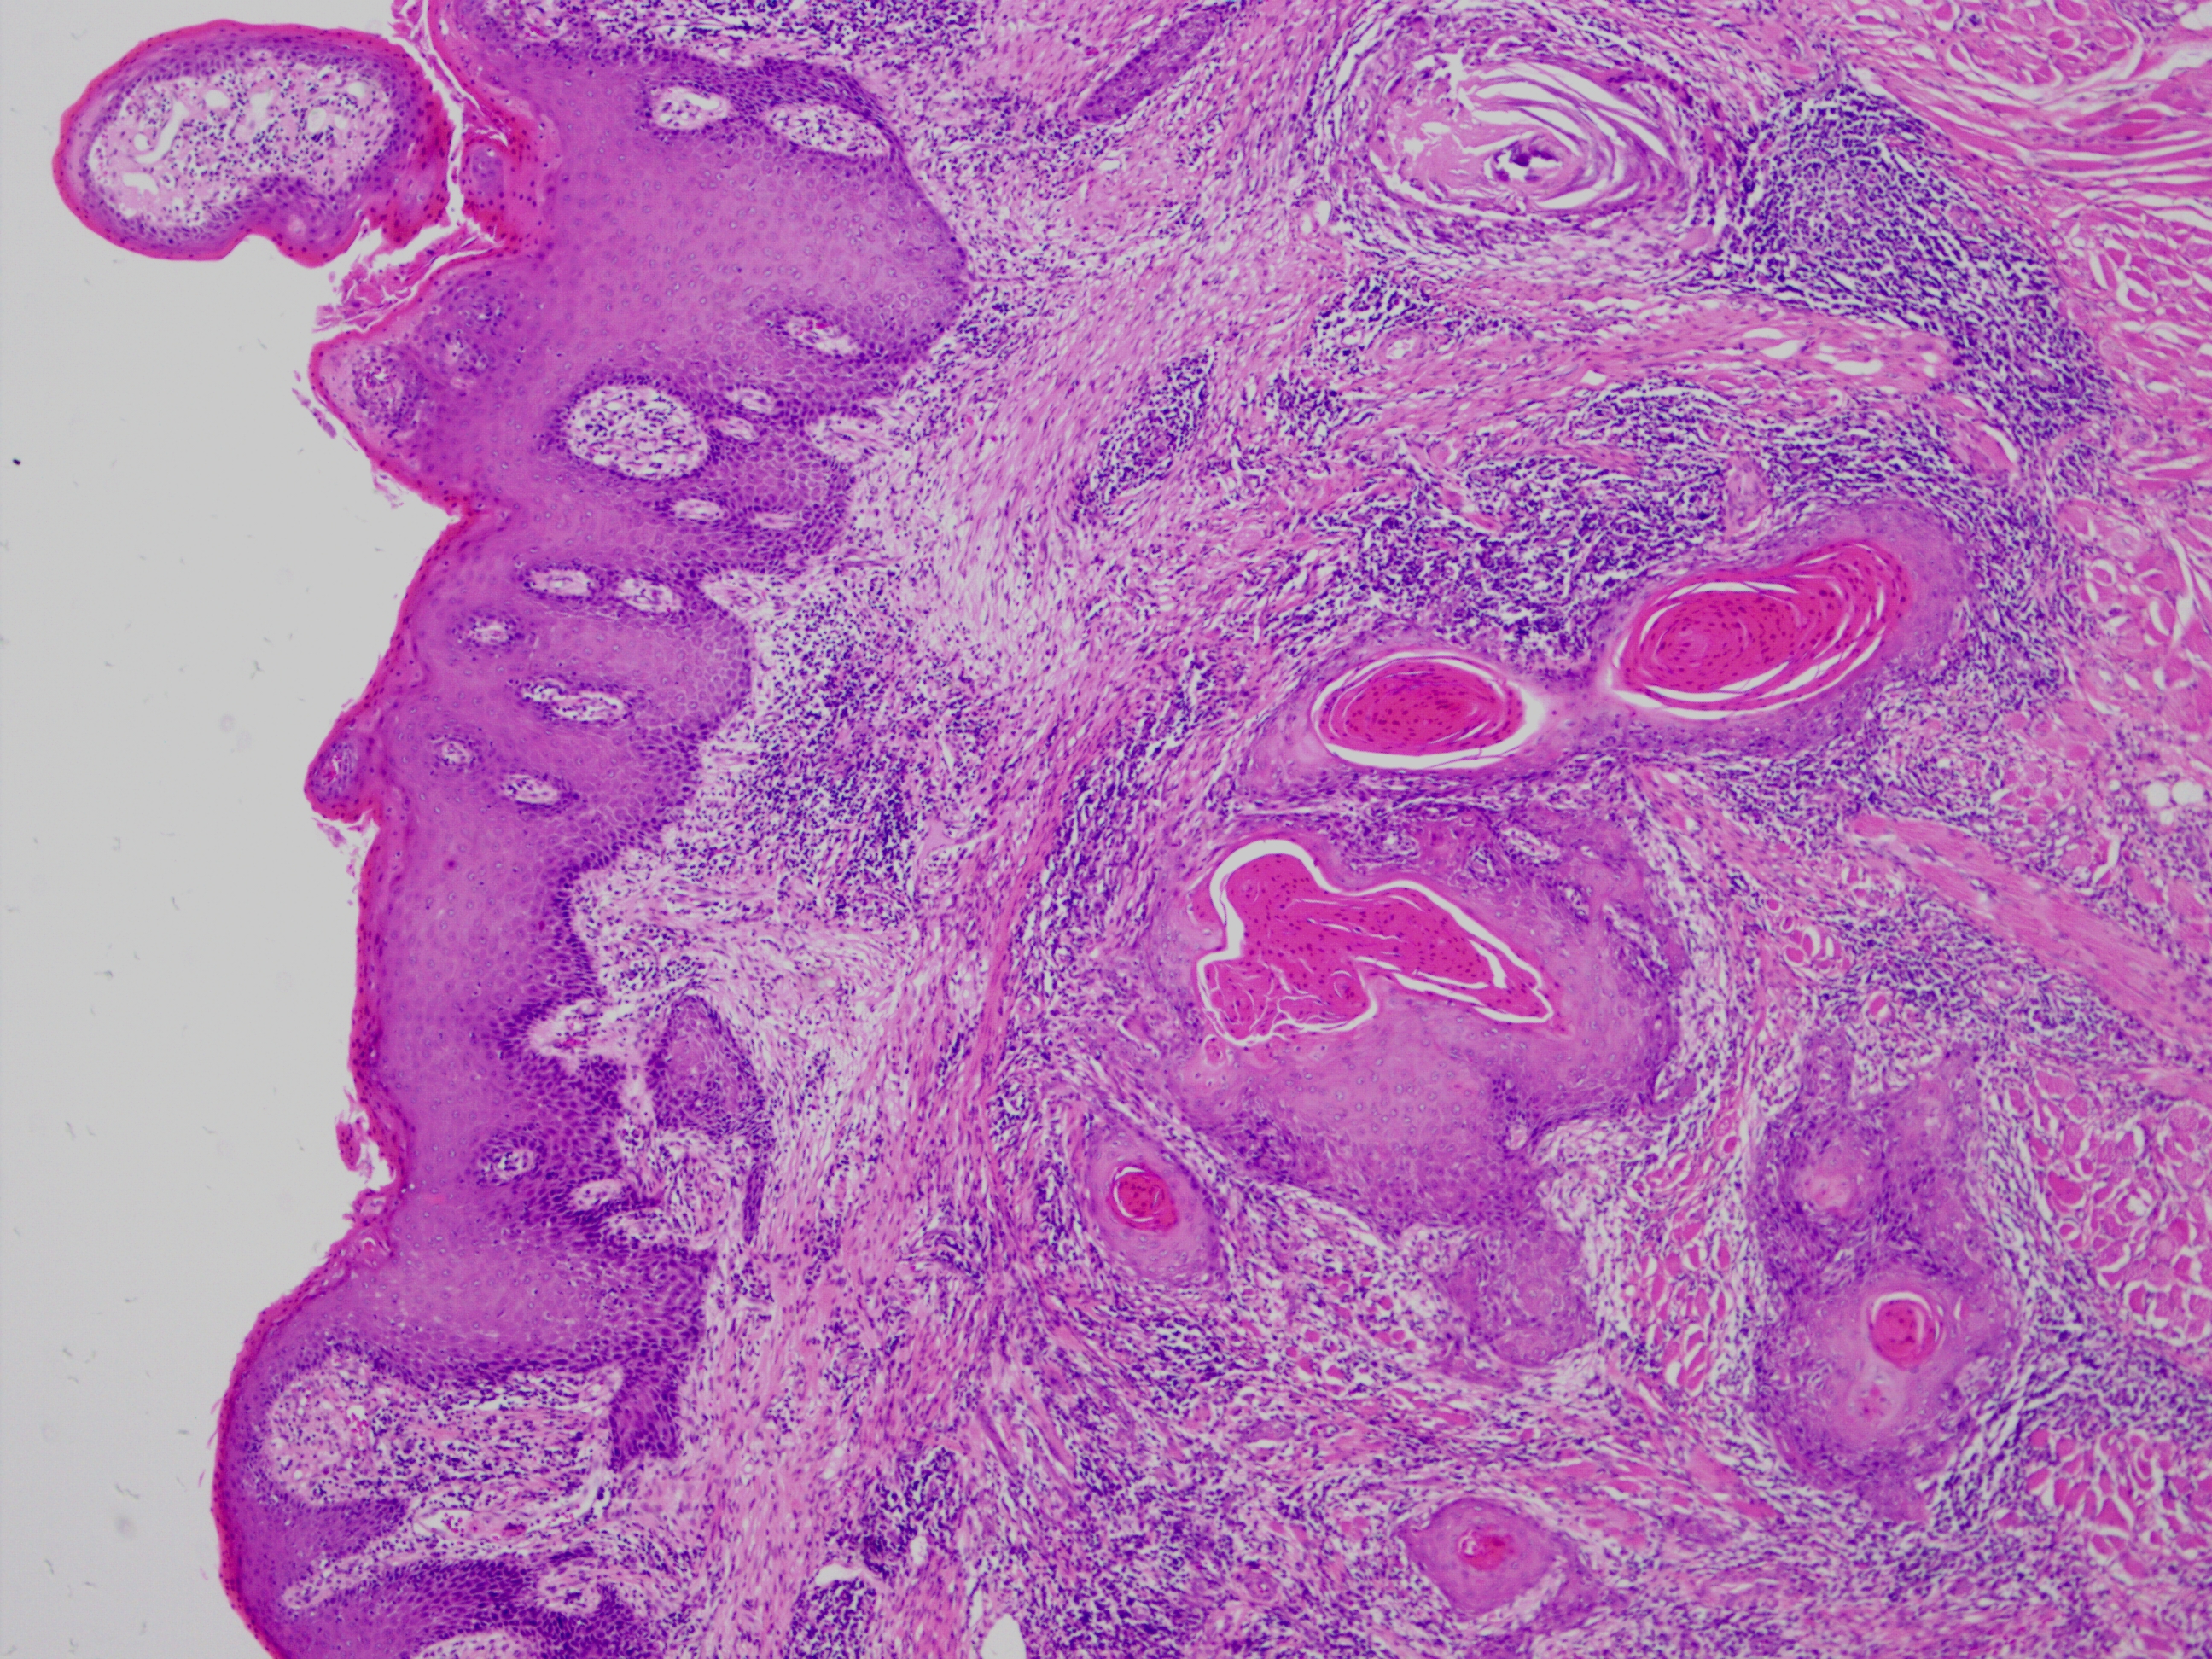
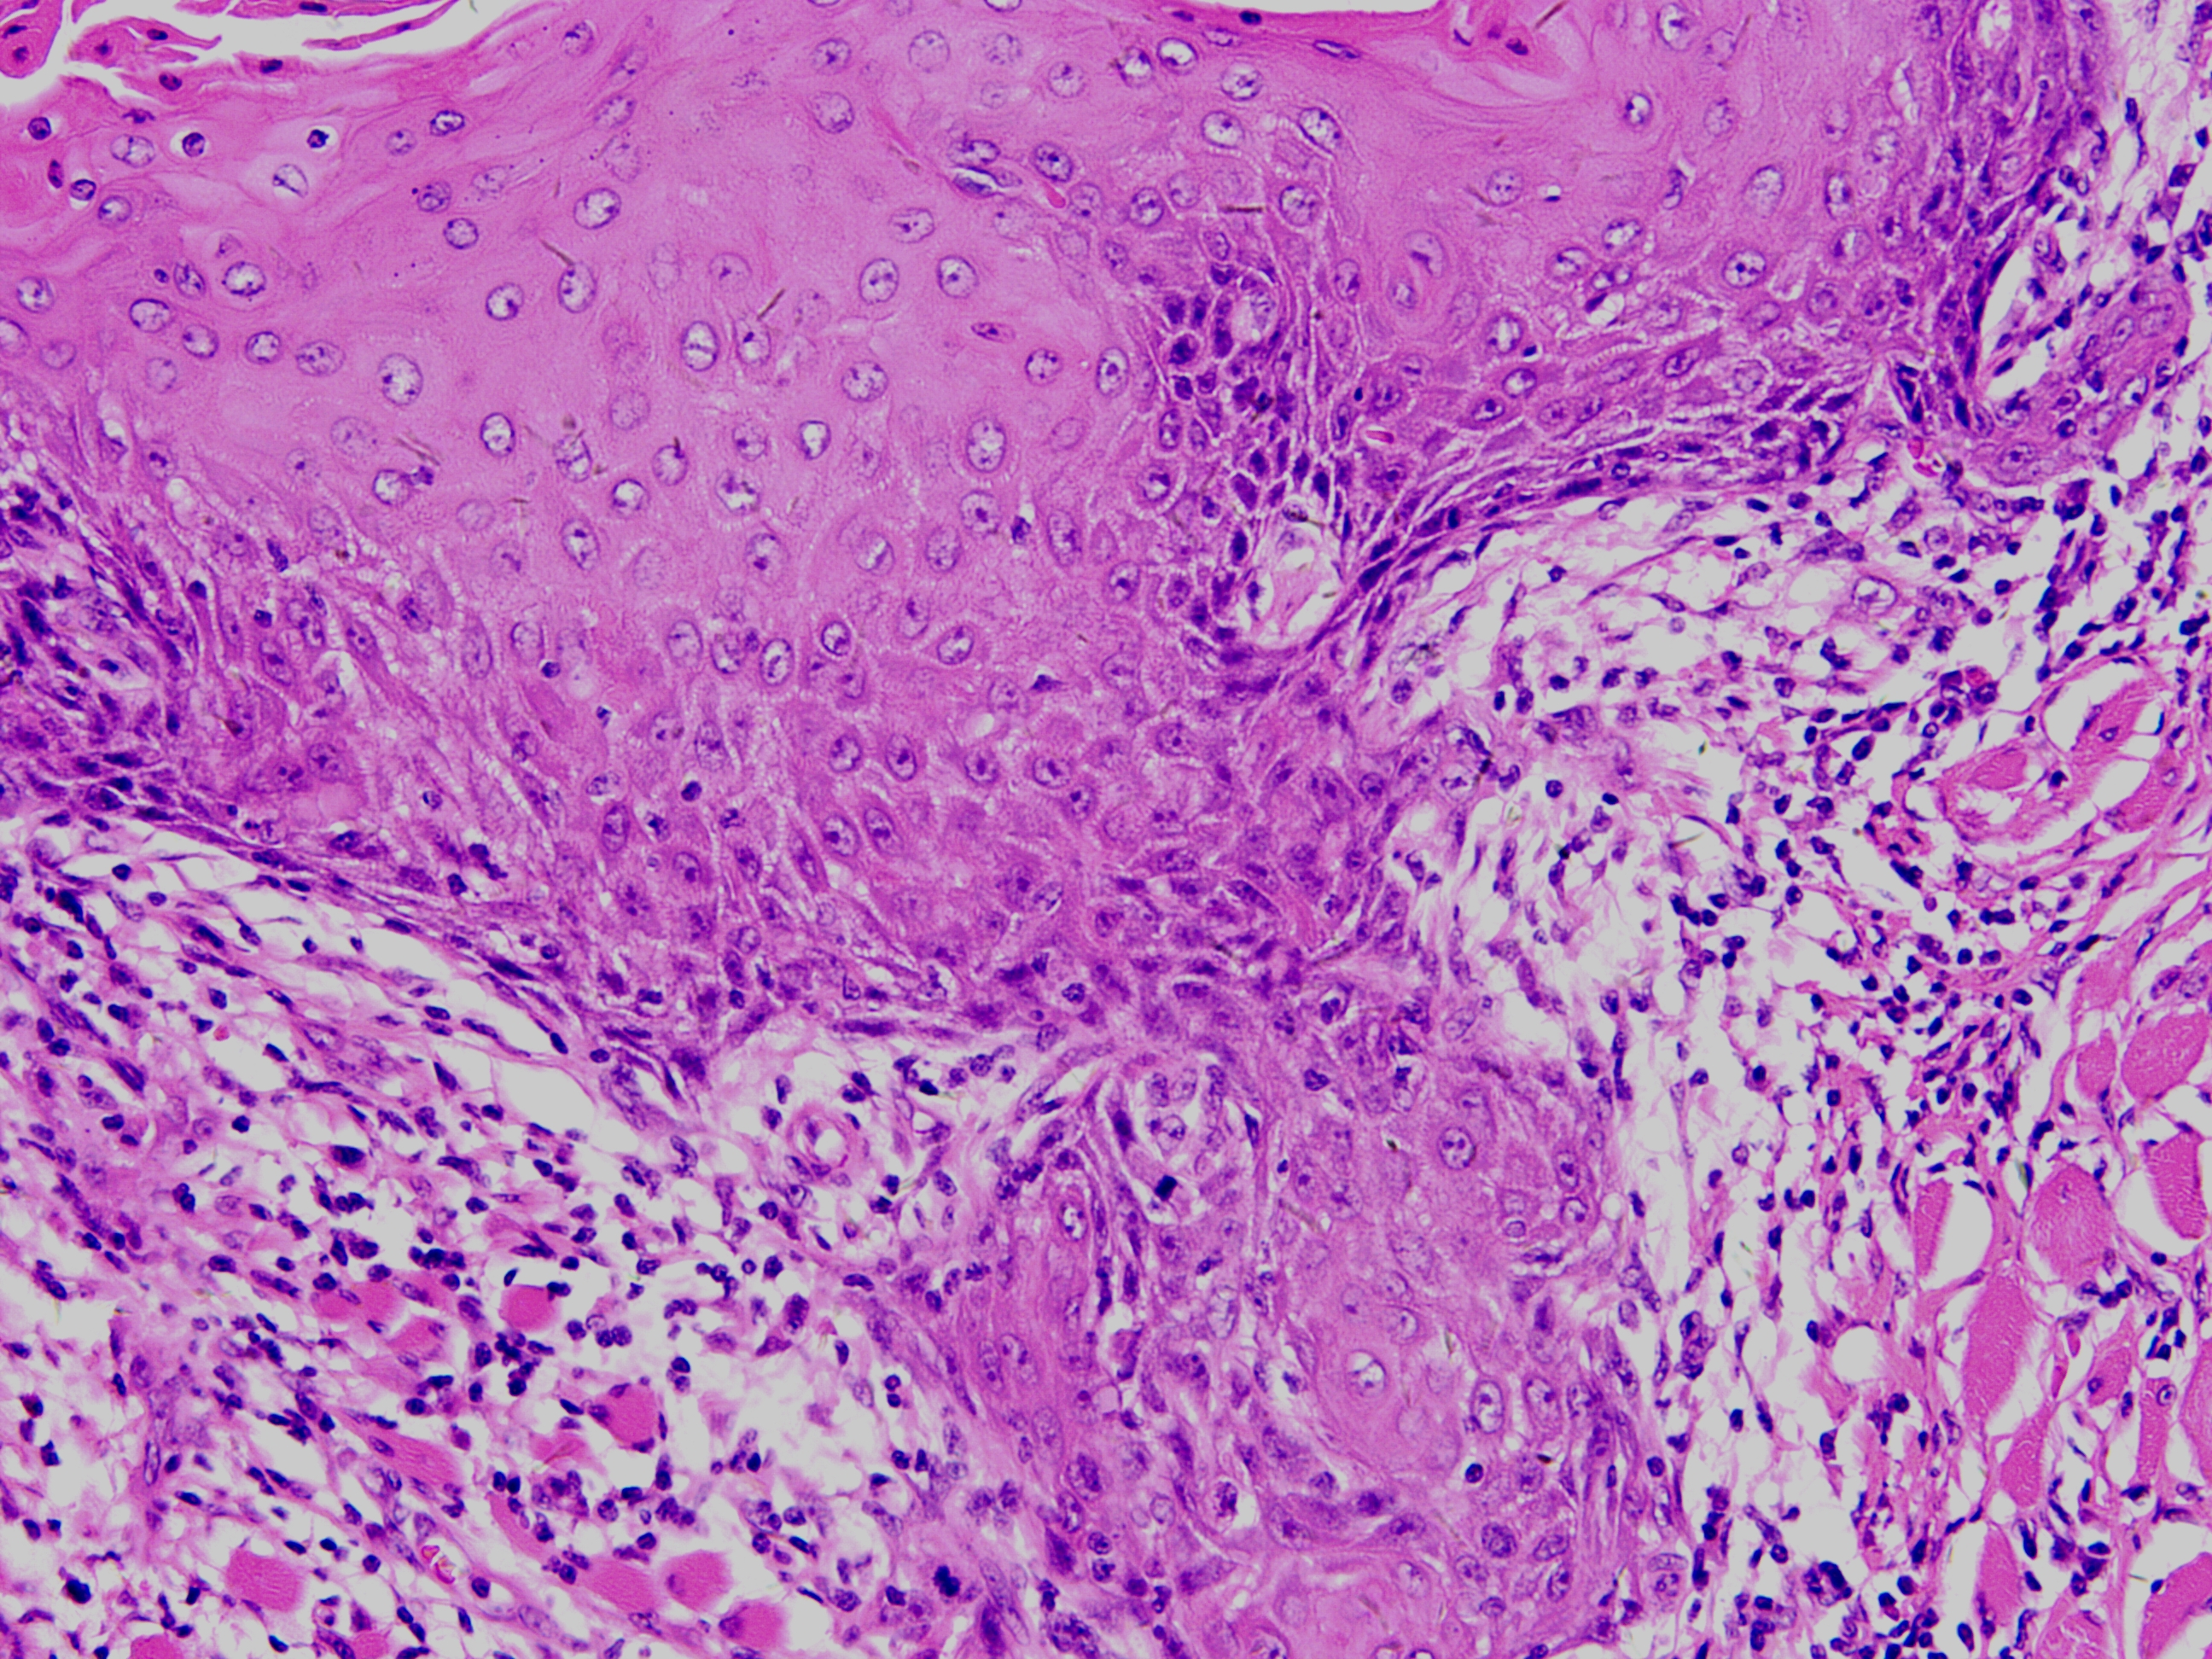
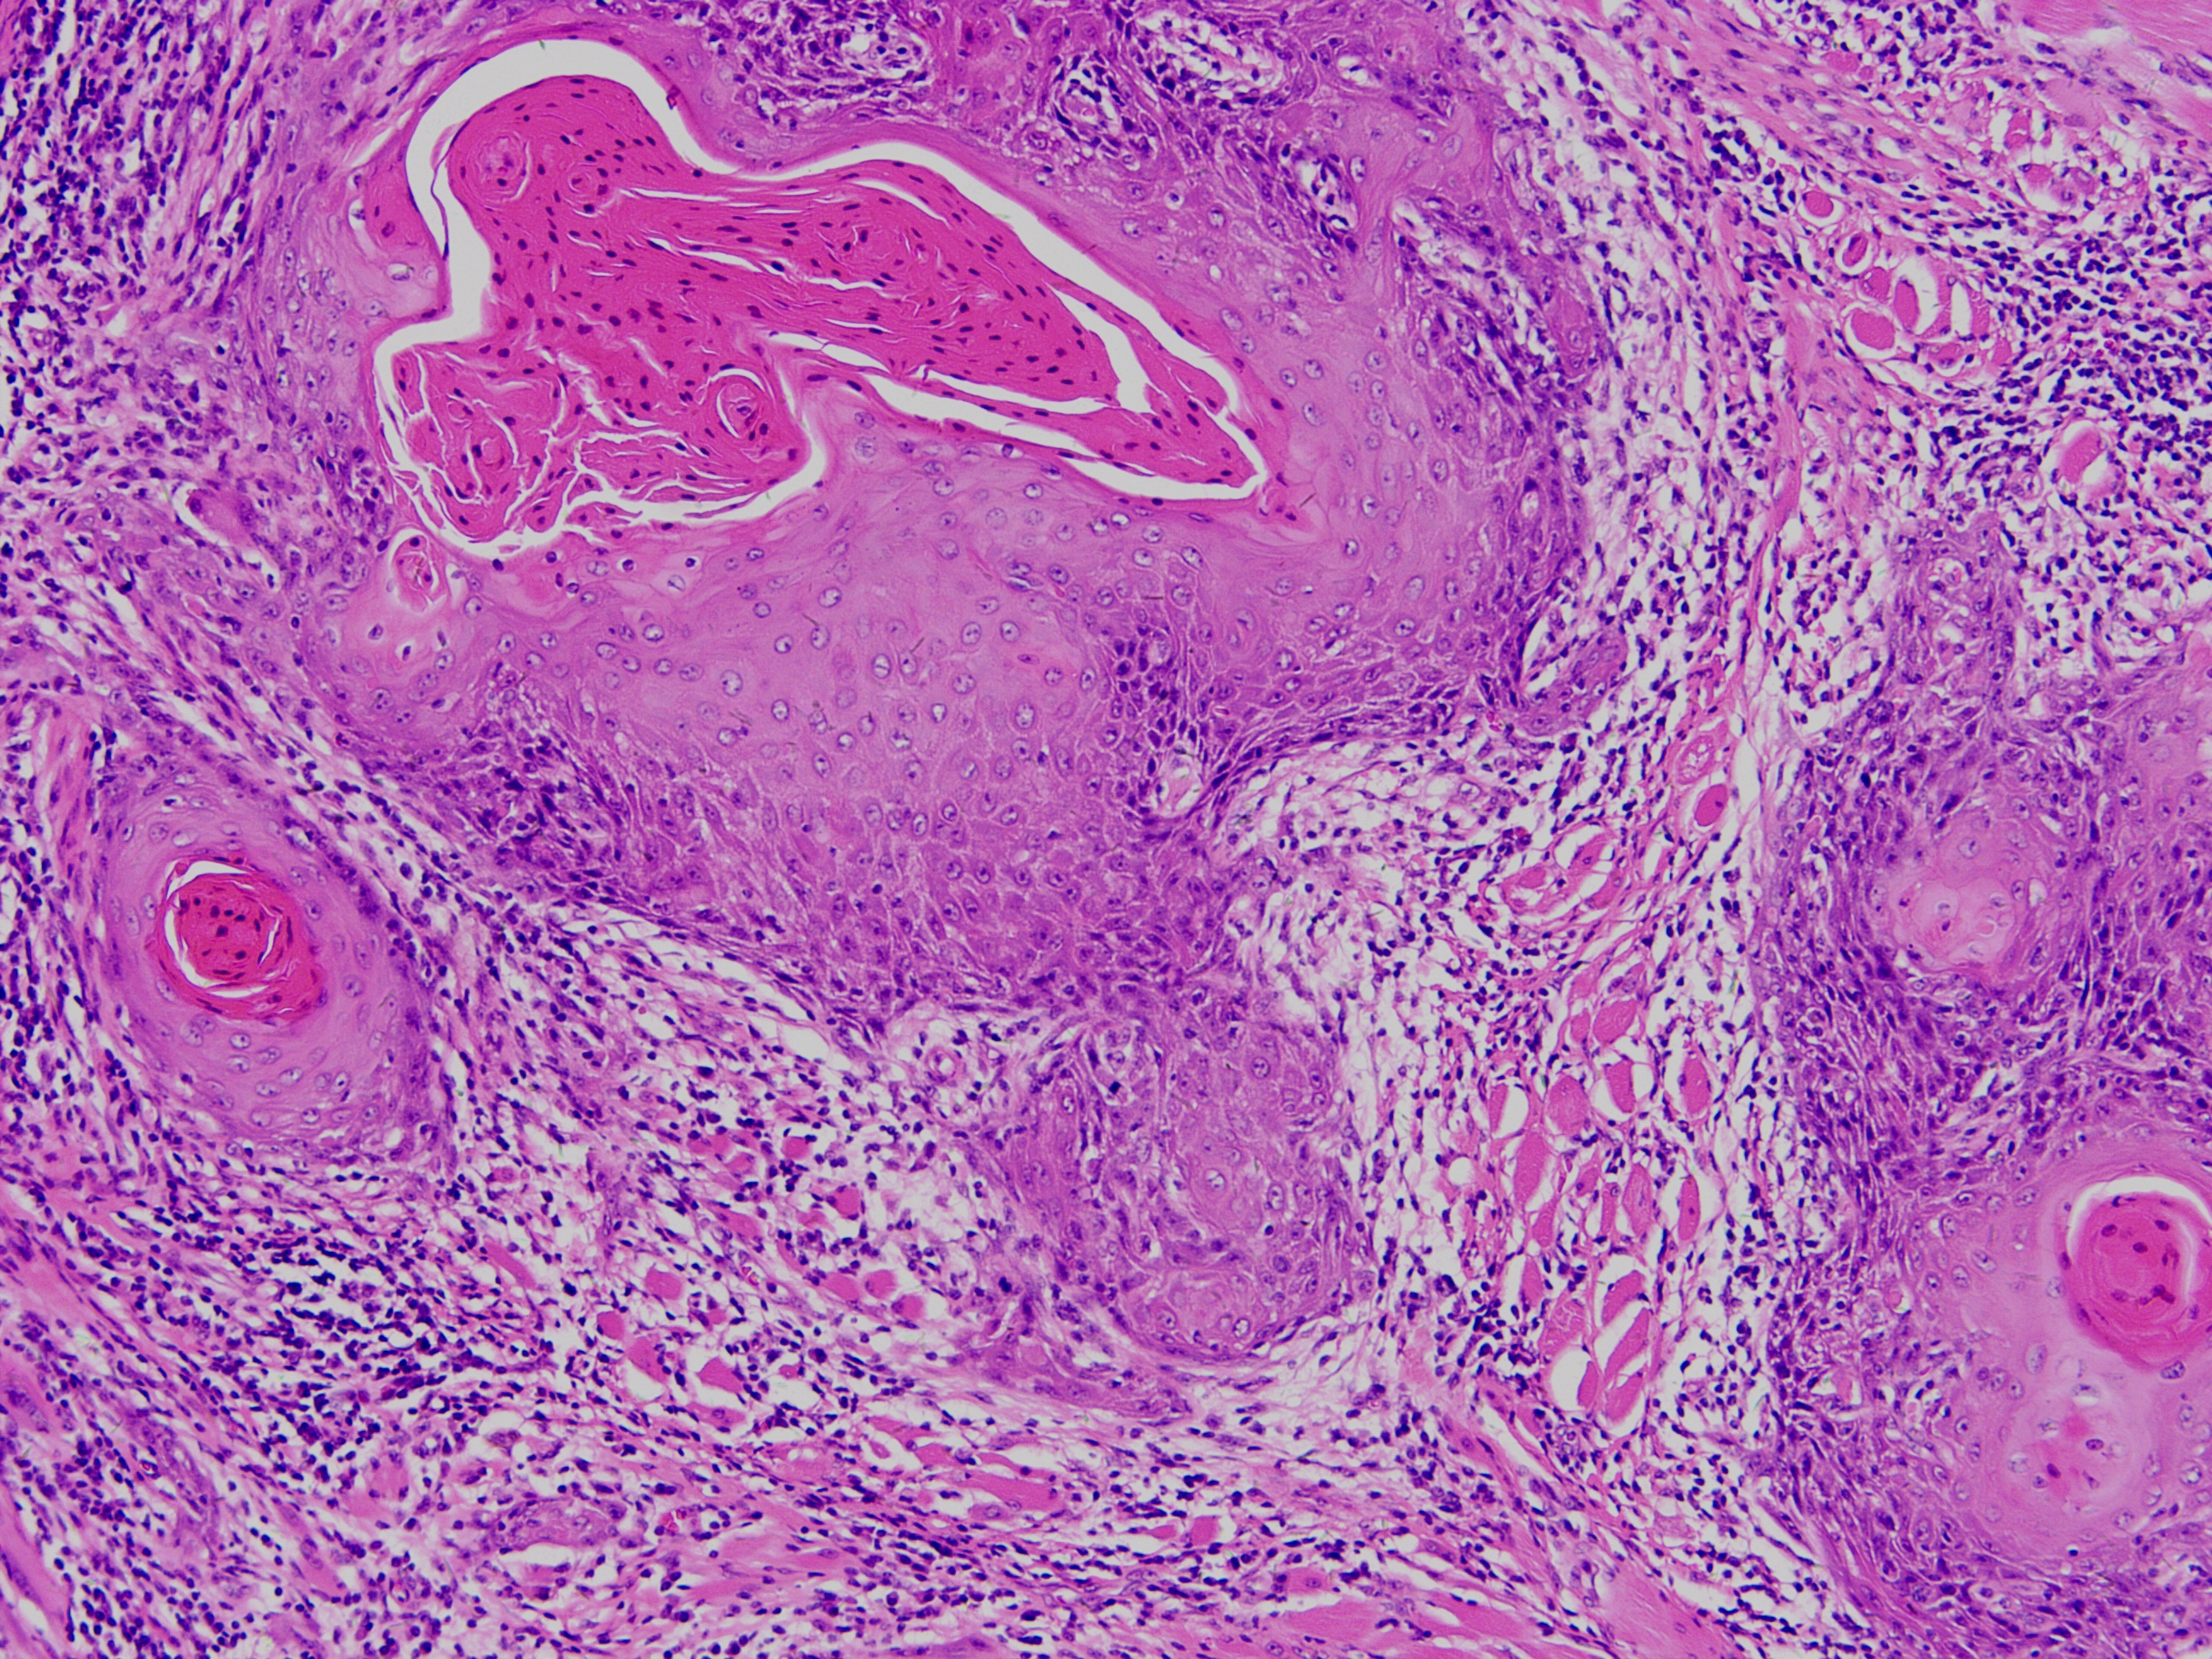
H&E-stained tissue from a patient who had surgery for a lesion of the tongue. The photos show the tumor at ×40, ×200 and ×100, in that order.
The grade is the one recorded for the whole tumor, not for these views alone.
Diagnosis: squamous cell carcinoma
Histologic grade: moderately differentiated